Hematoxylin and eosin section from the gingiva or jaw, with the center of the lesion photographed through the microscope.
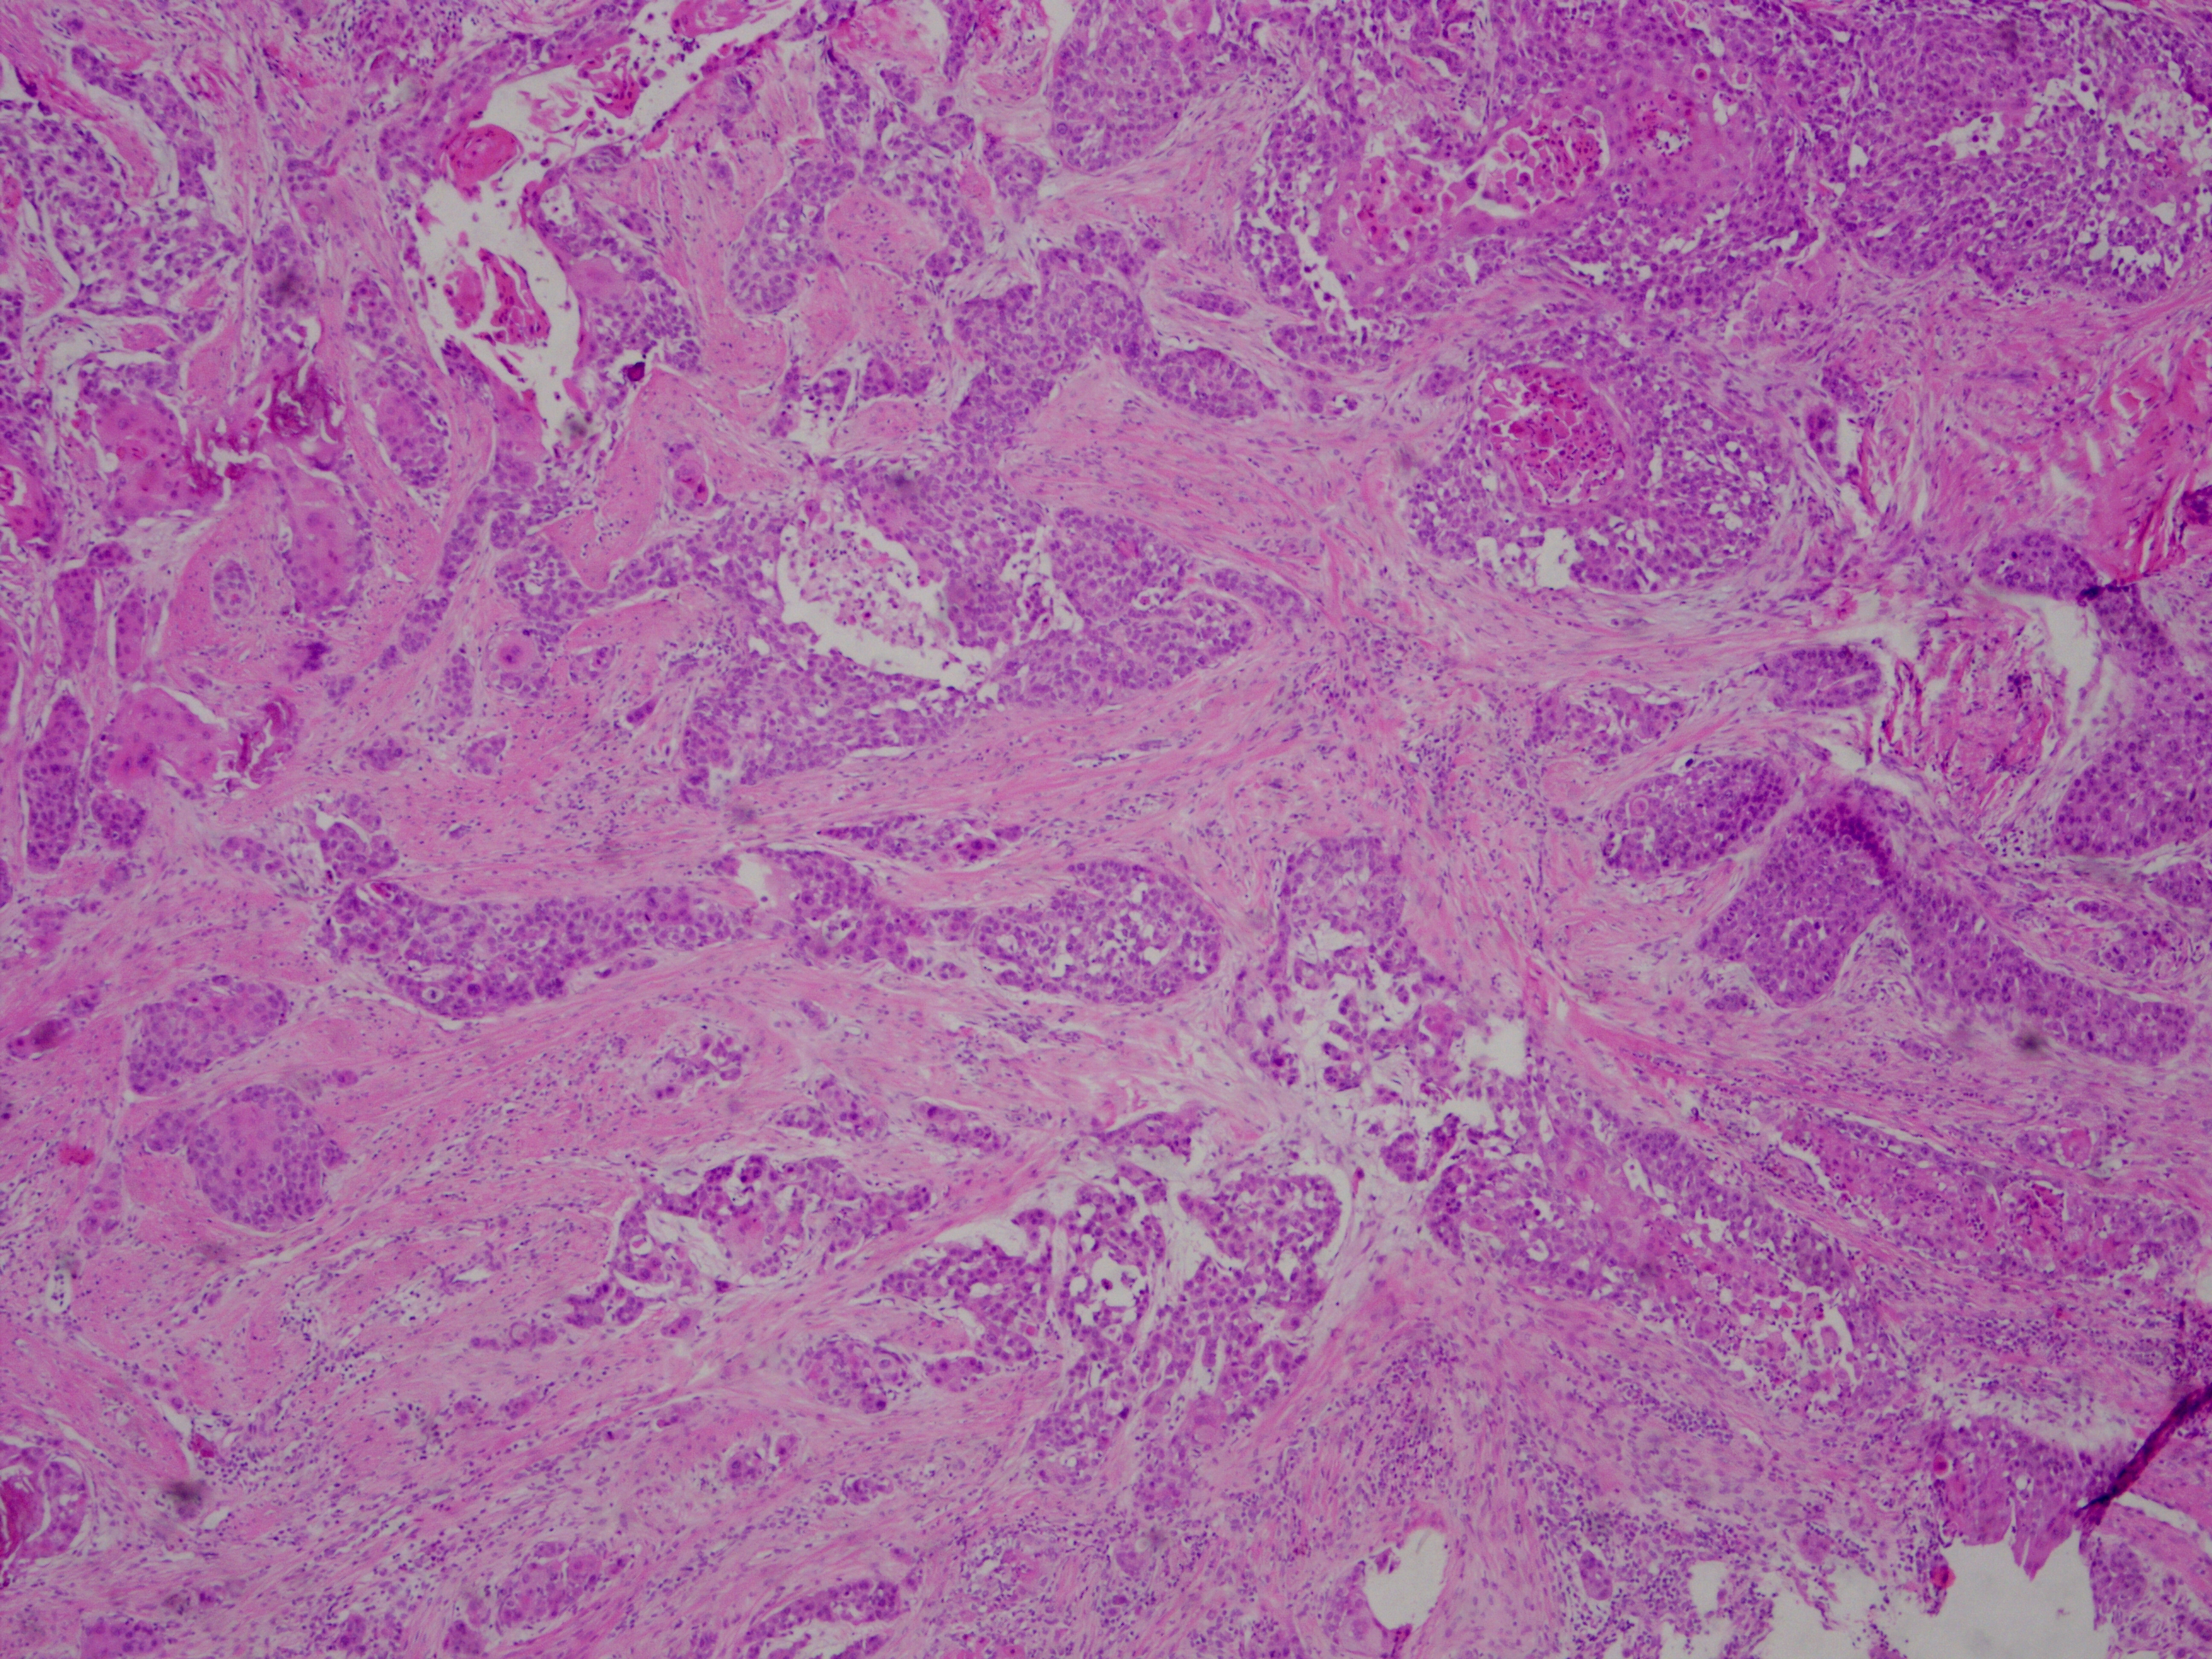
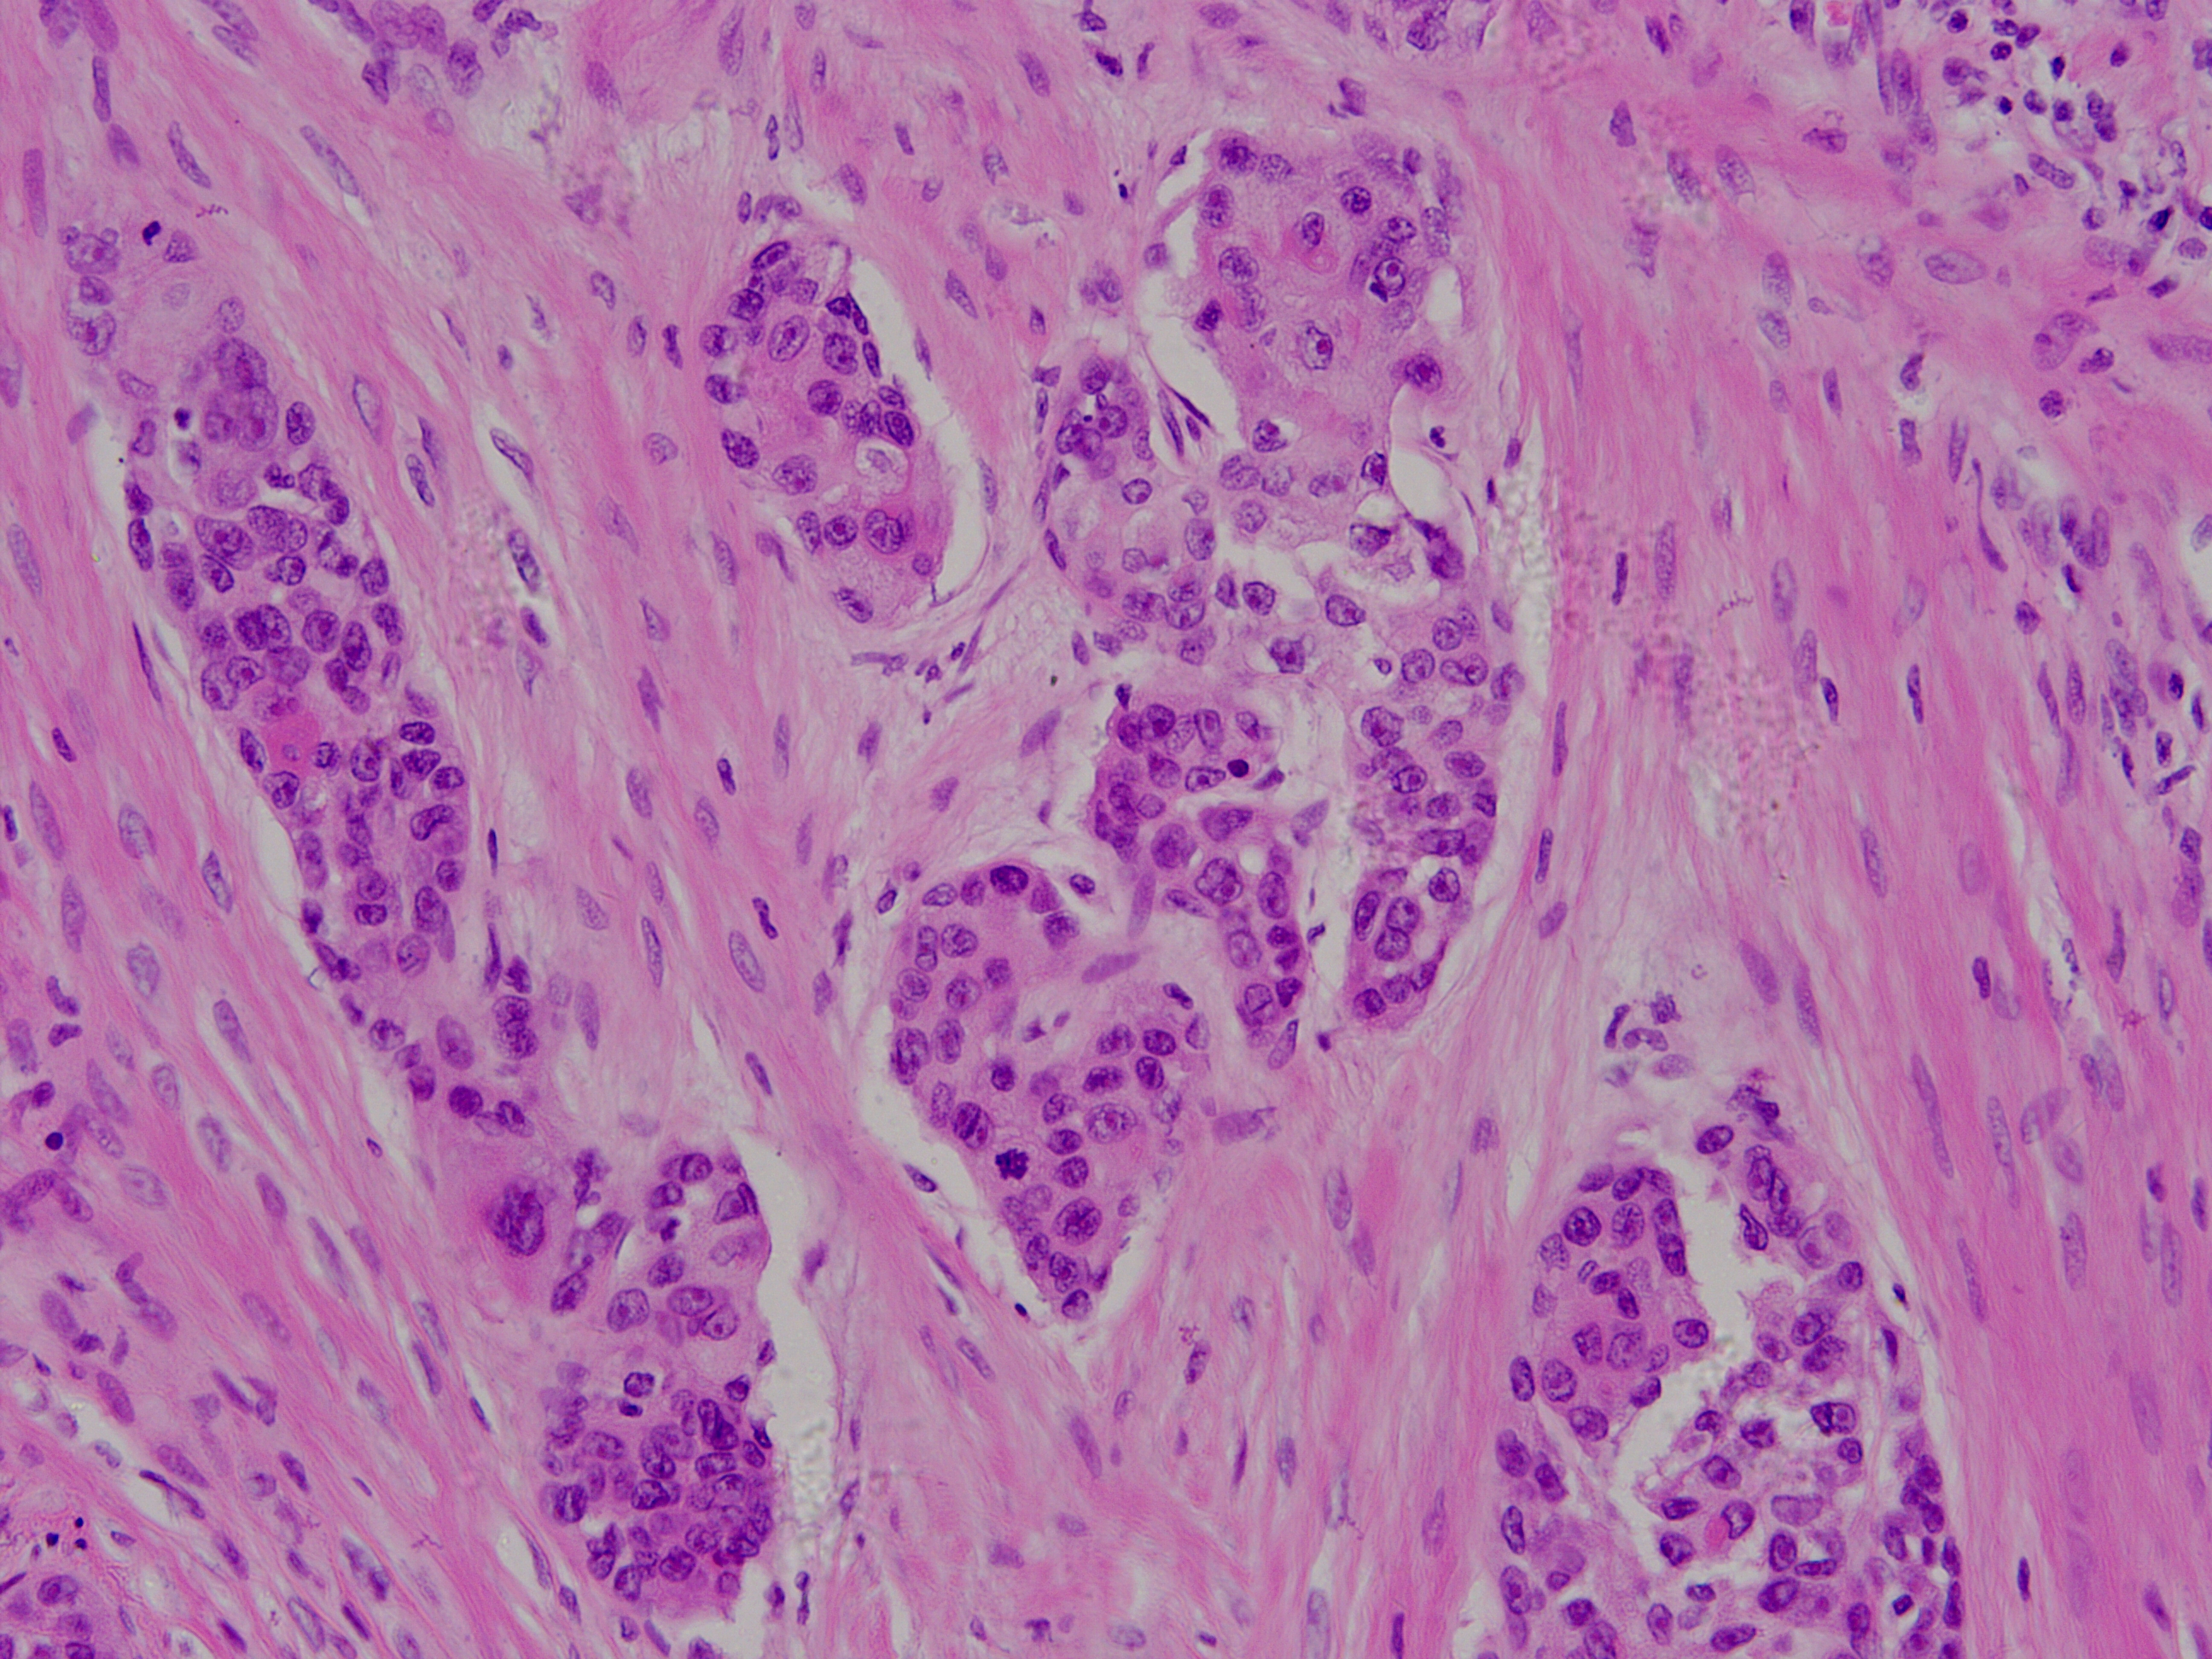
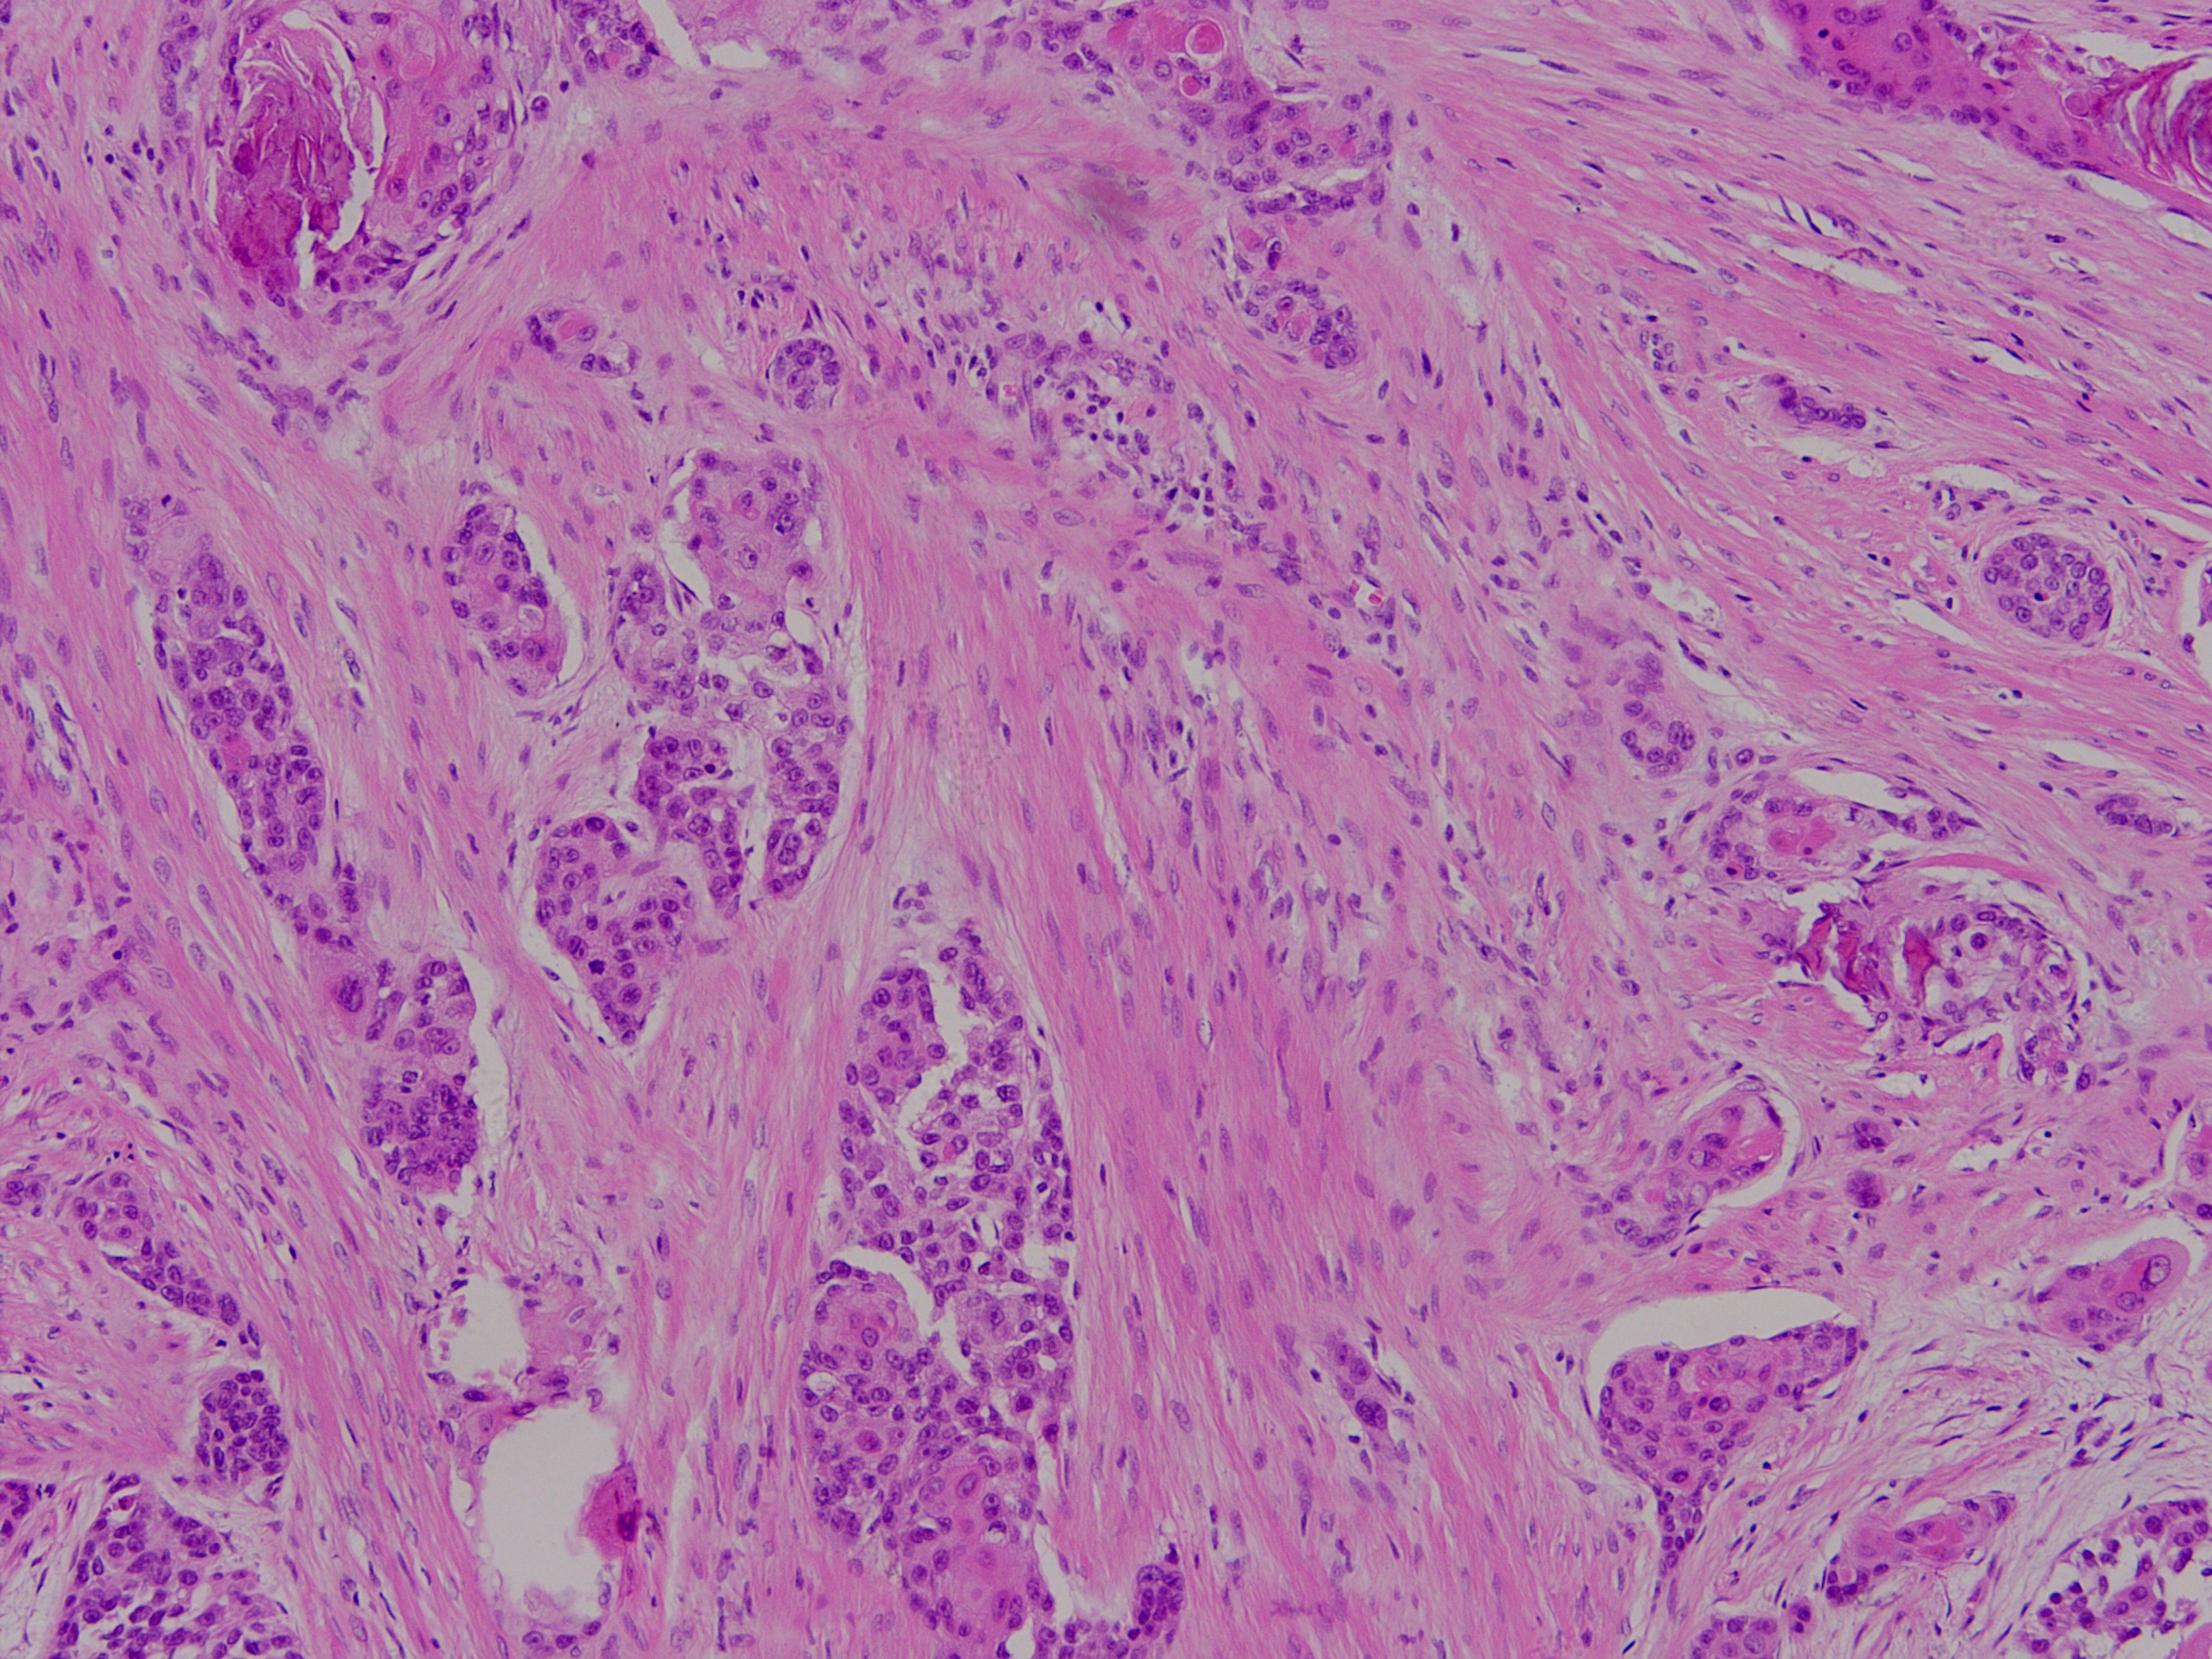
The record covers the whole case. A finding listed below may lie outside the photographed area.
{"diagnosis": "oral squamous cell carcinoma", "differentiation": "moderately differentiated", "recorded_in_chart": {"vascular_invasion": false, "perineural_invasion": false, "lymph_node_metastasis": false, "surgical_margin": "negative"}}